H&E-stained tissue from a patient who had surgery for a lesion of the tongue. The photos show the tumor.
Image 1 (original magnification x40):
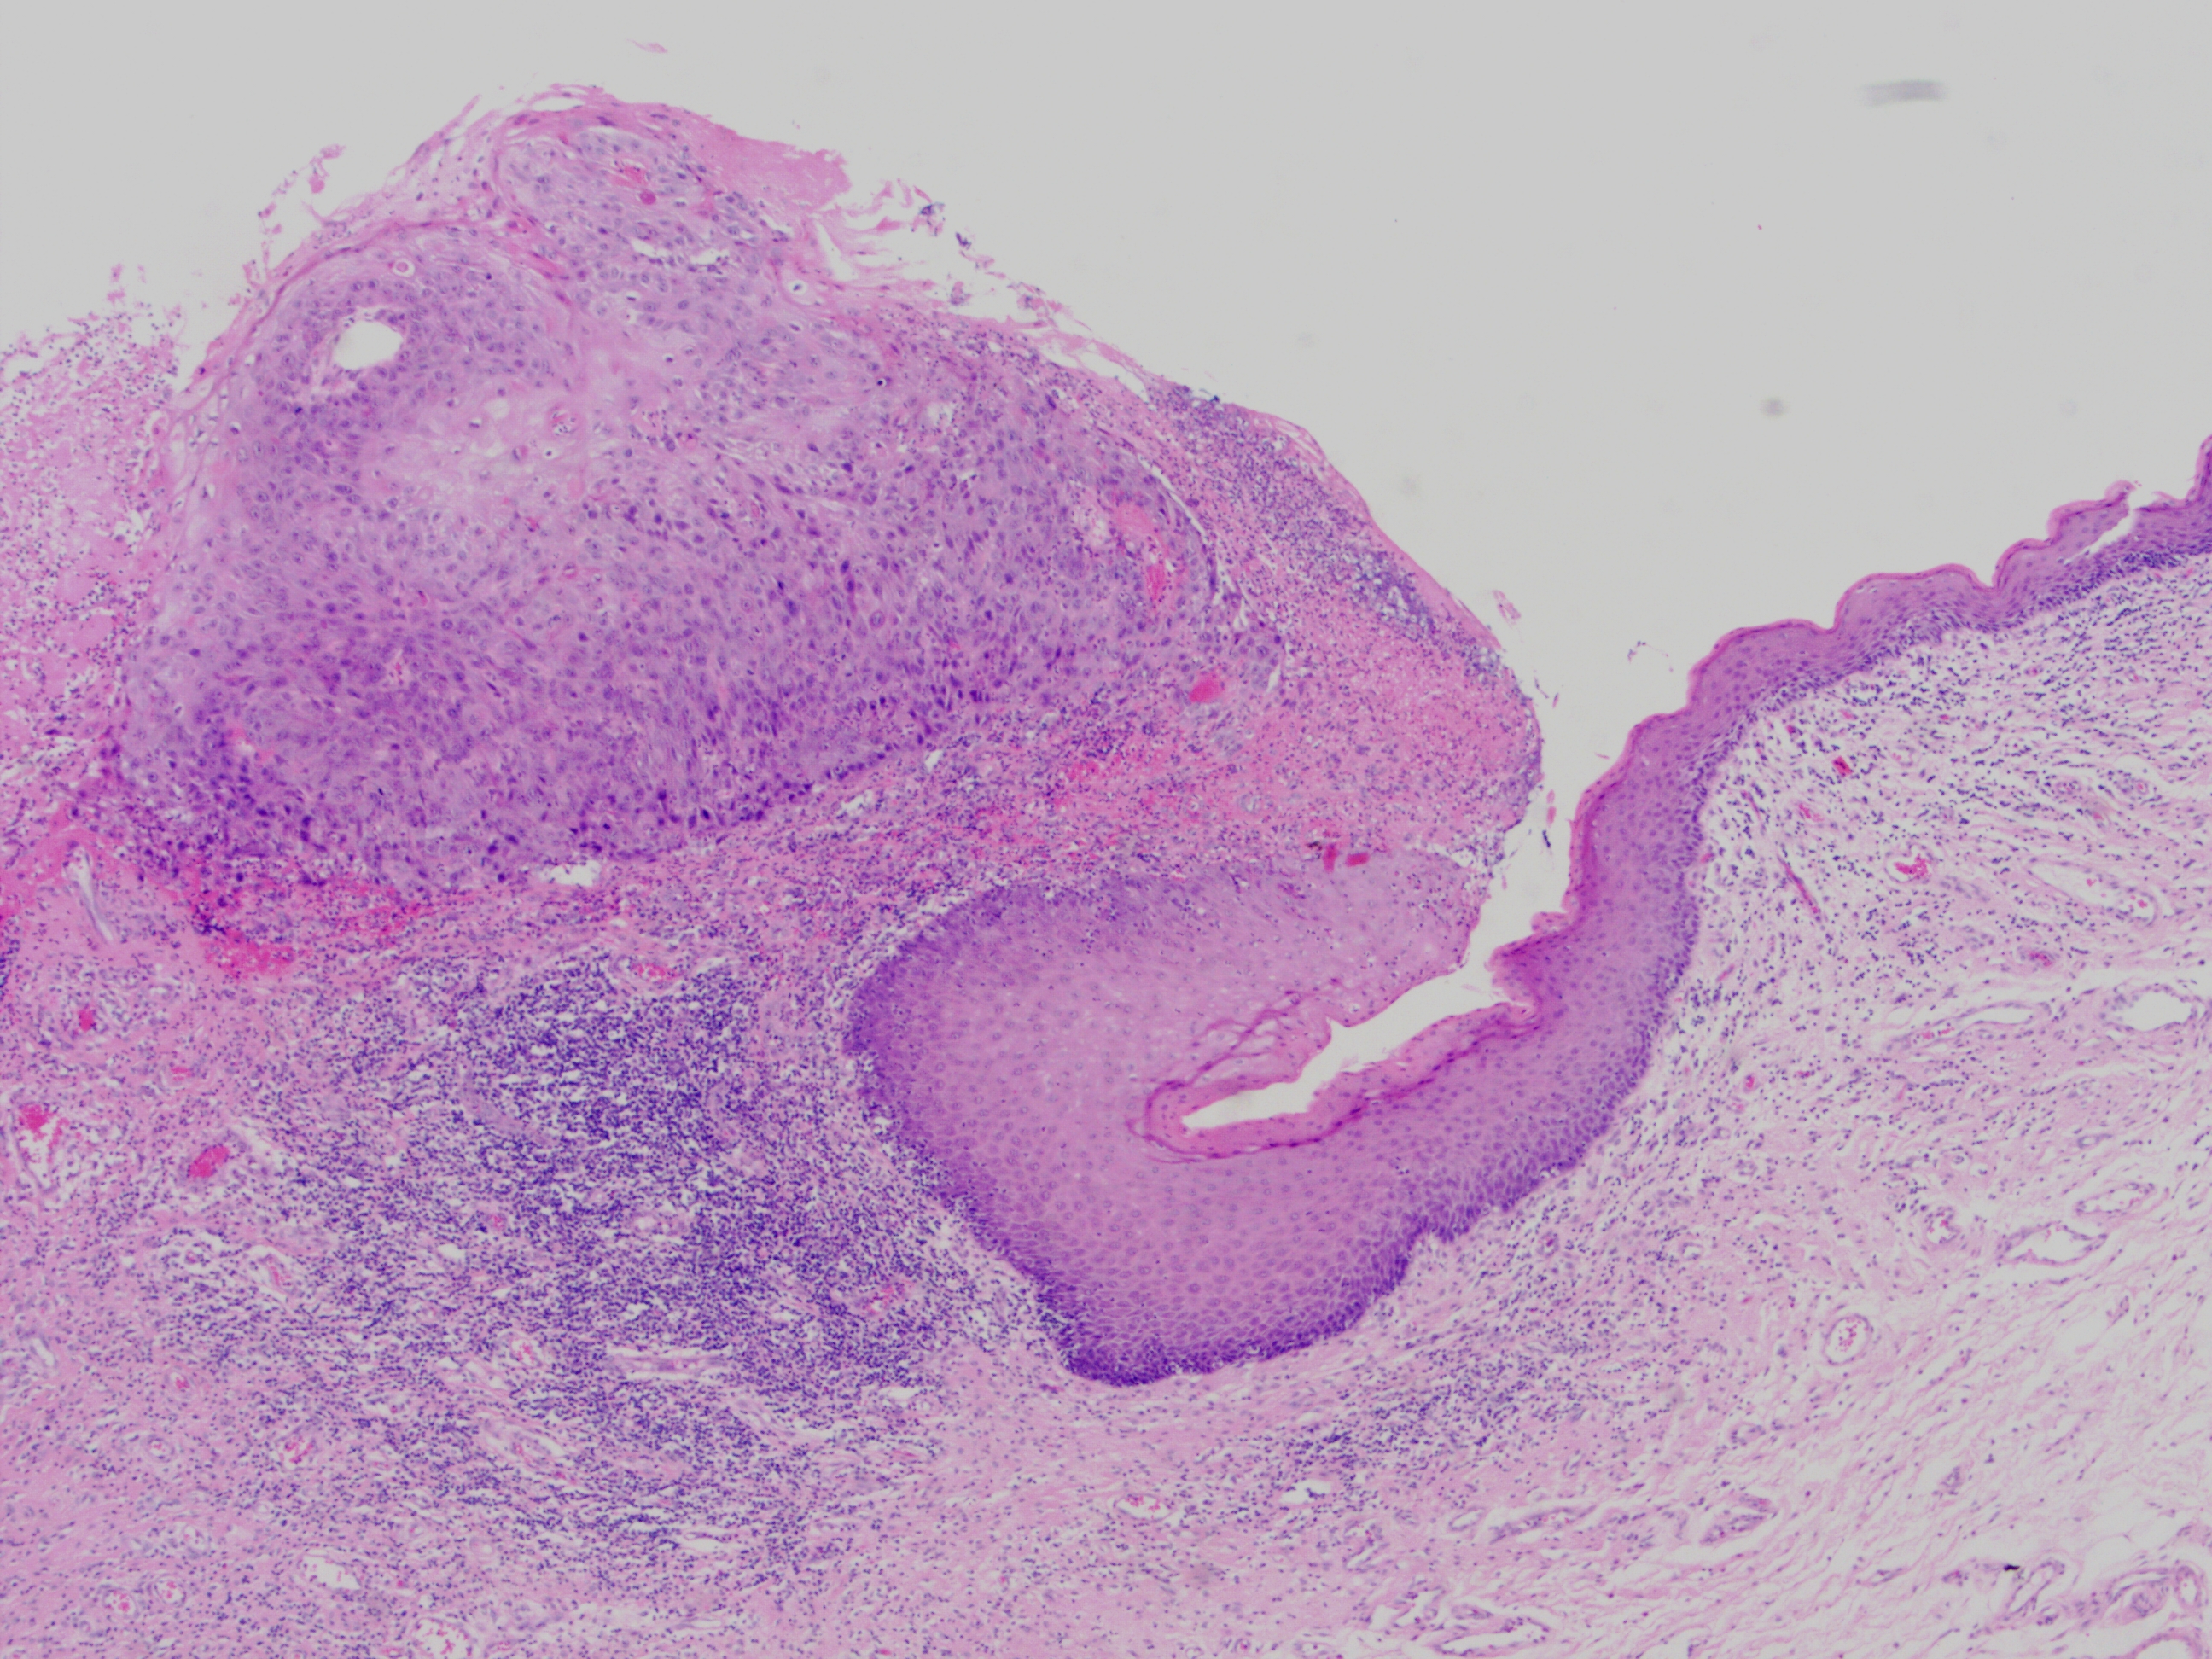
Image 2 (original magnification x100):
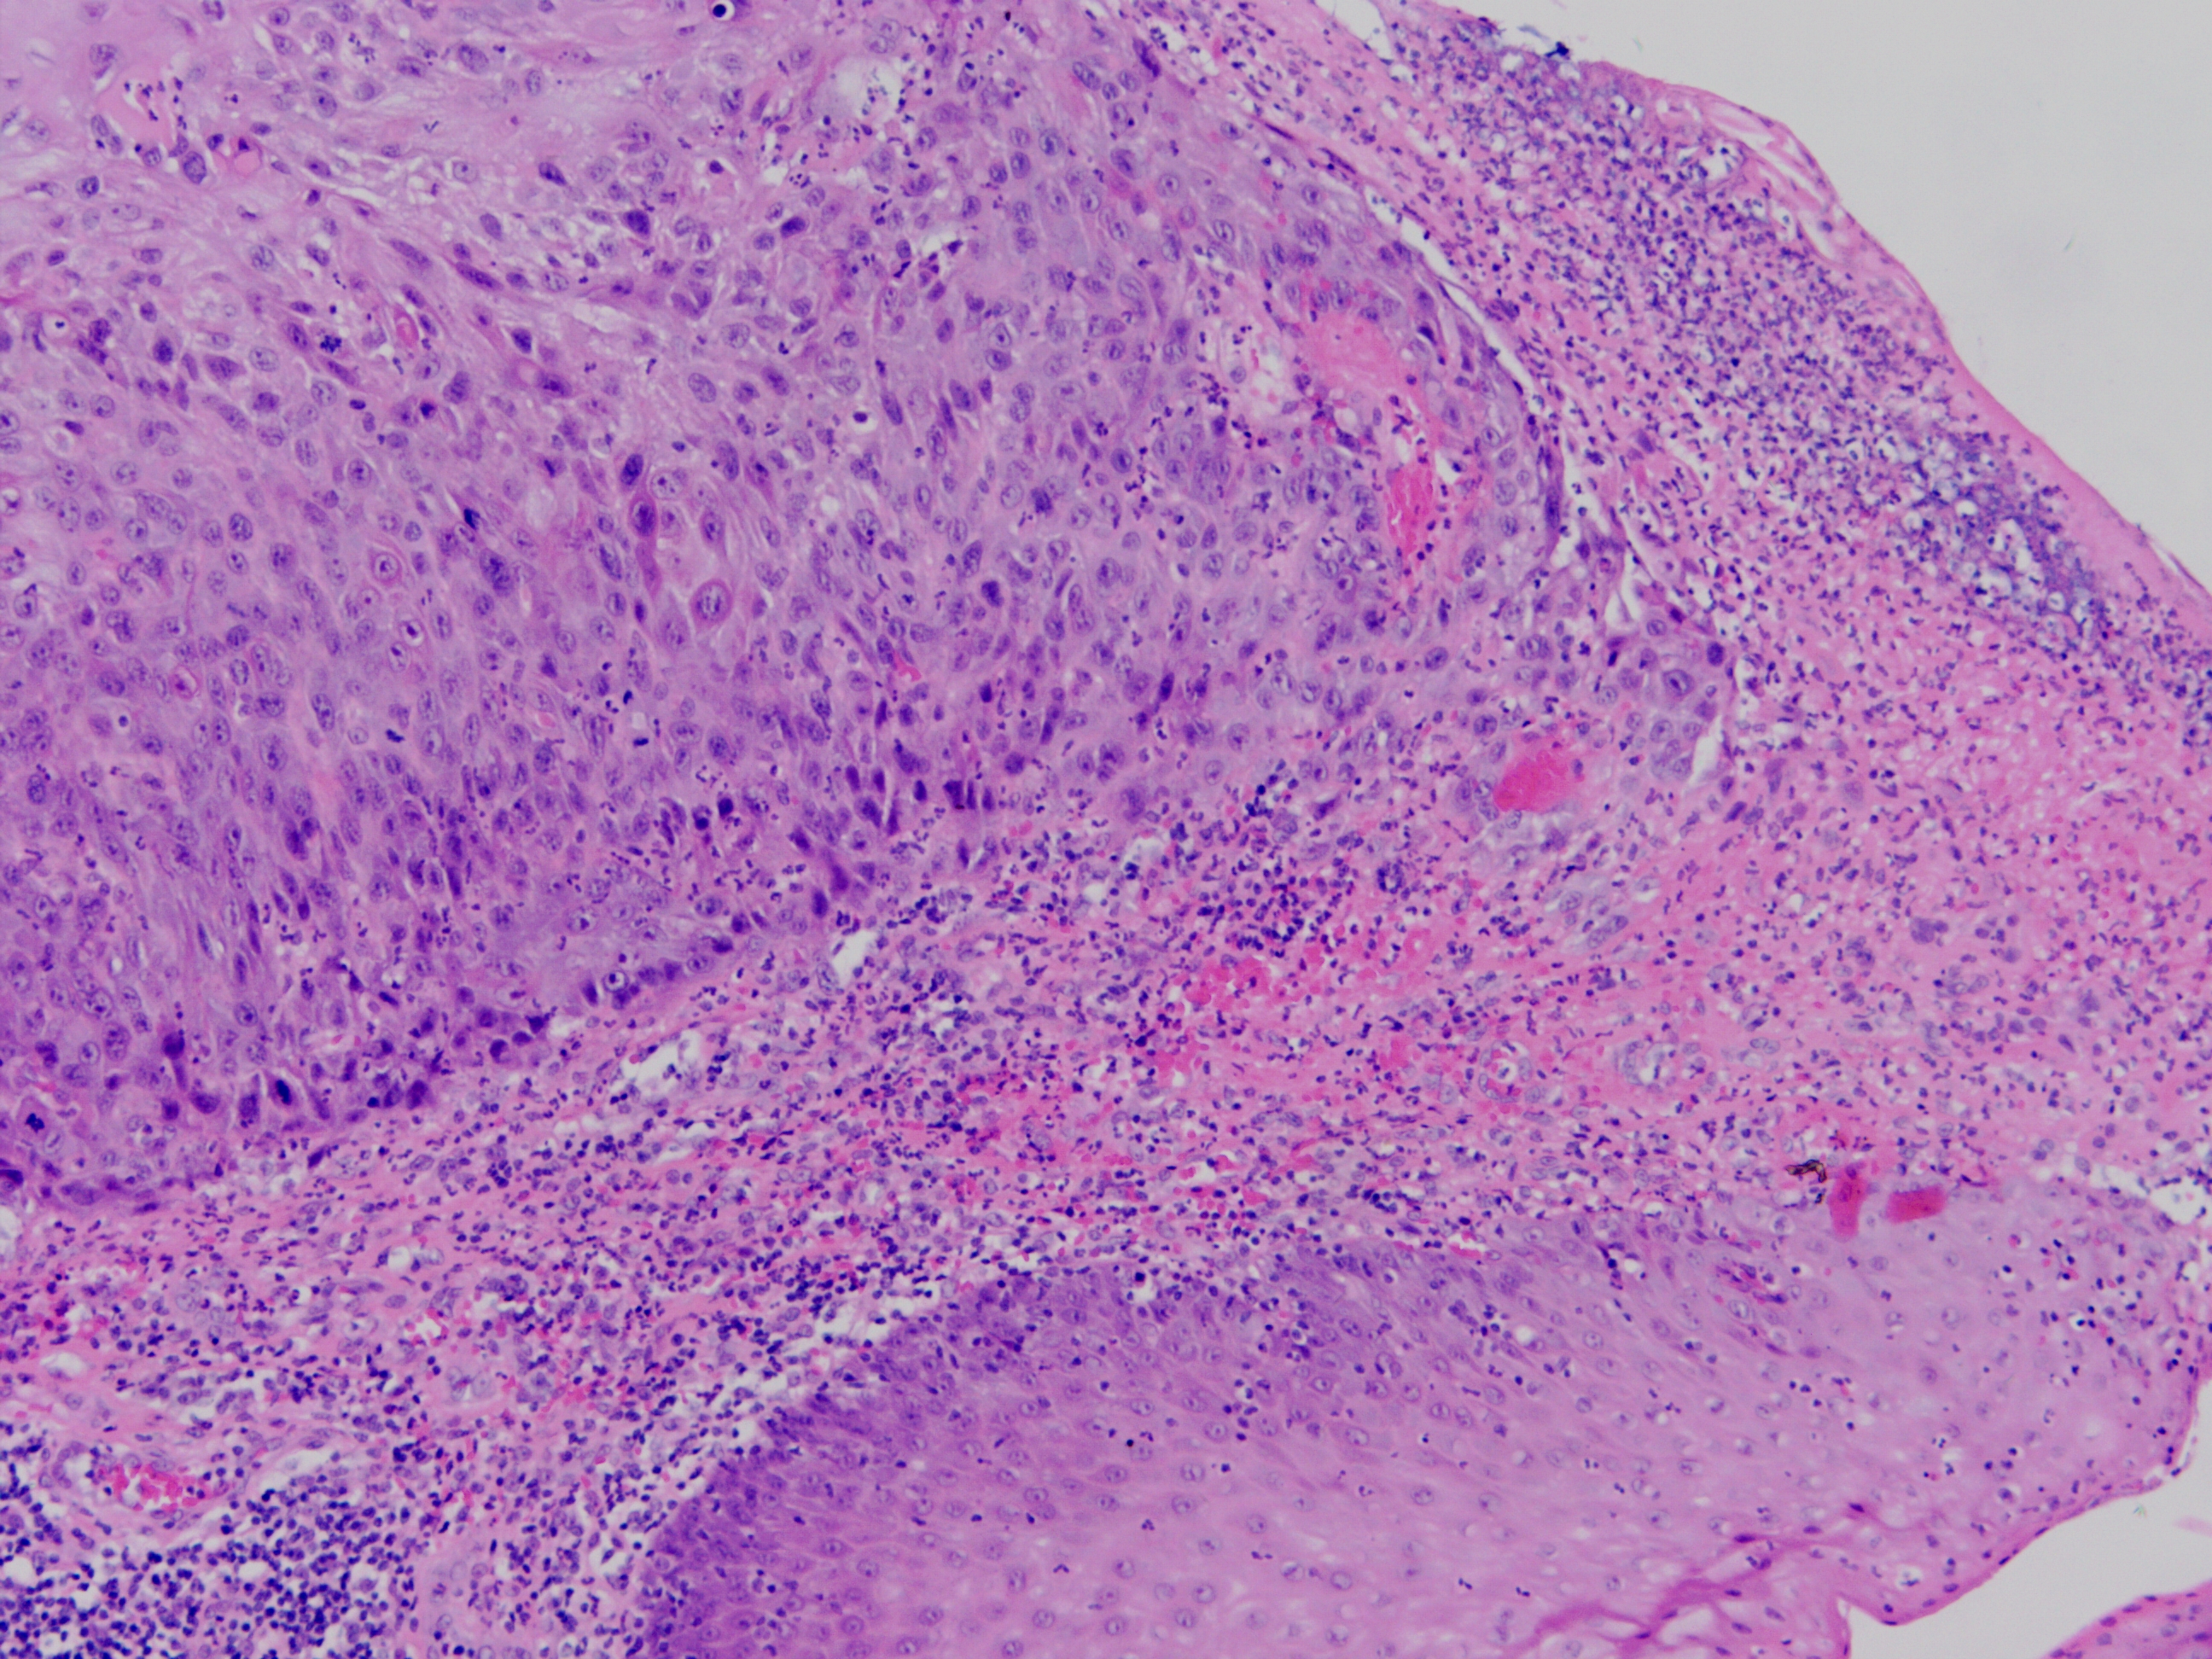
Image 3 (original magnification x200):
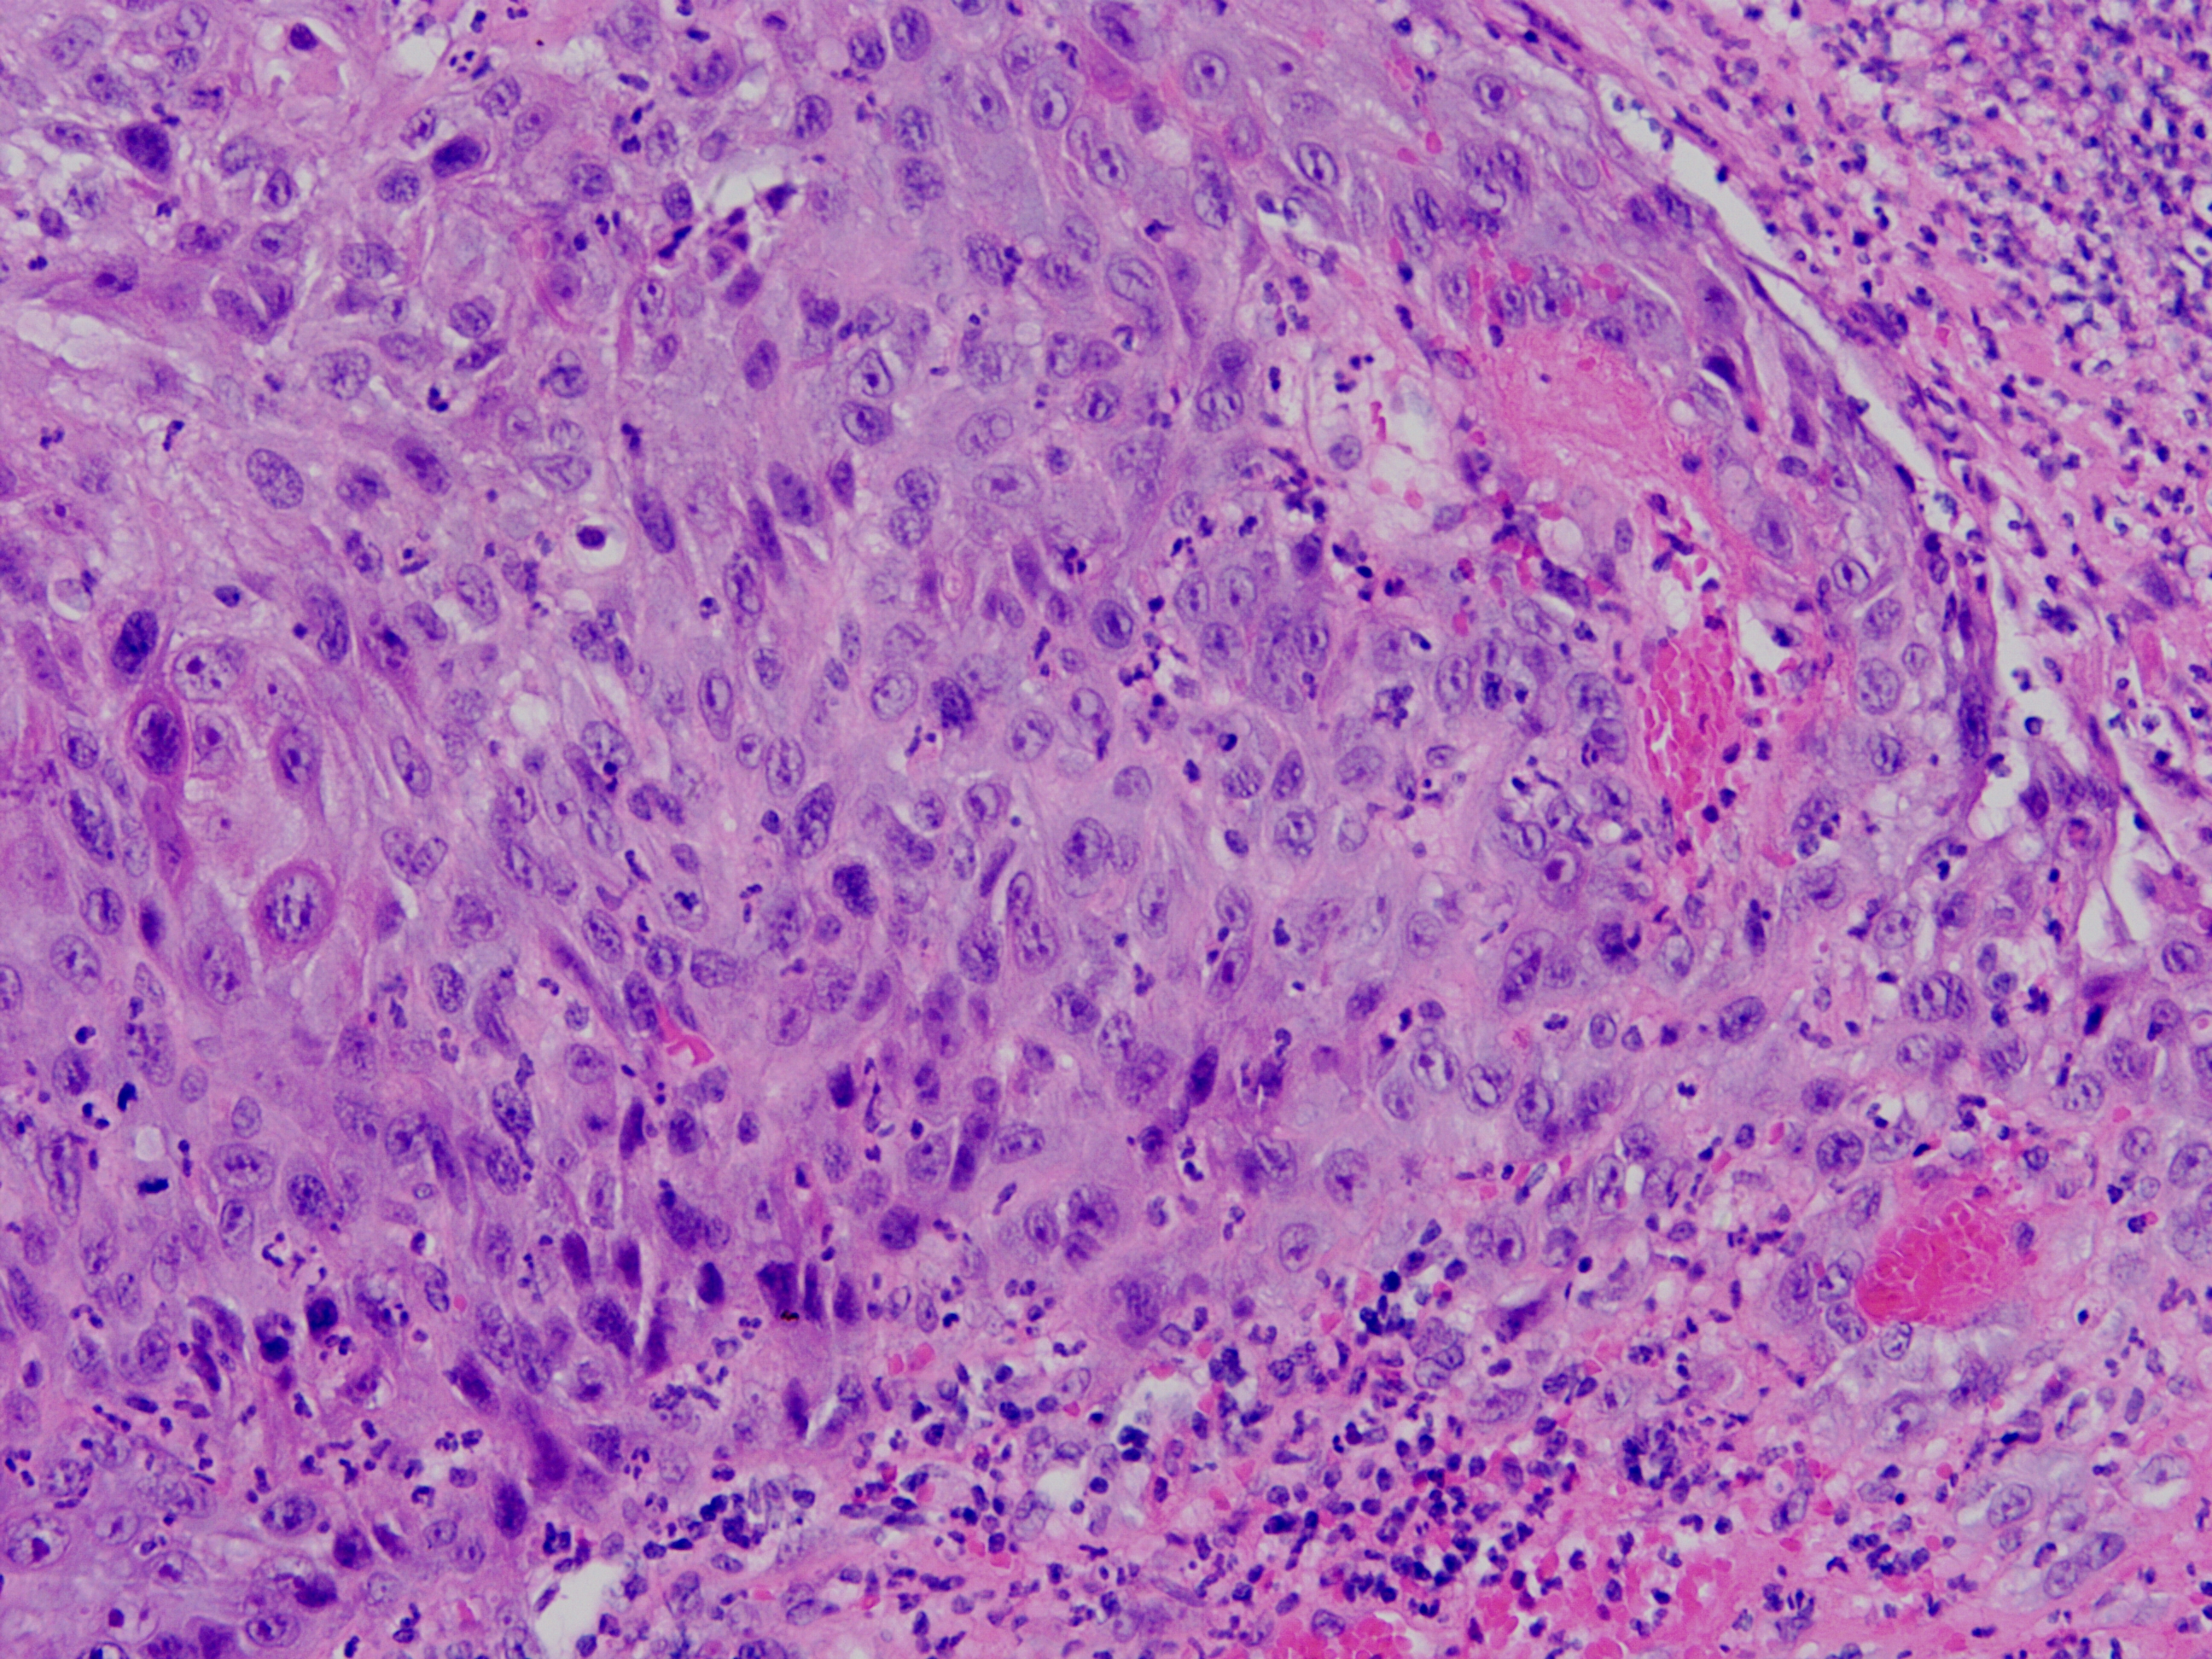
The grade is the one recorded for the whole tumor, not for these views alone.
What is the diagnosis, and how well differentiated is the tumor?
Moderately differentiated squamous cell carcinoma (G2).